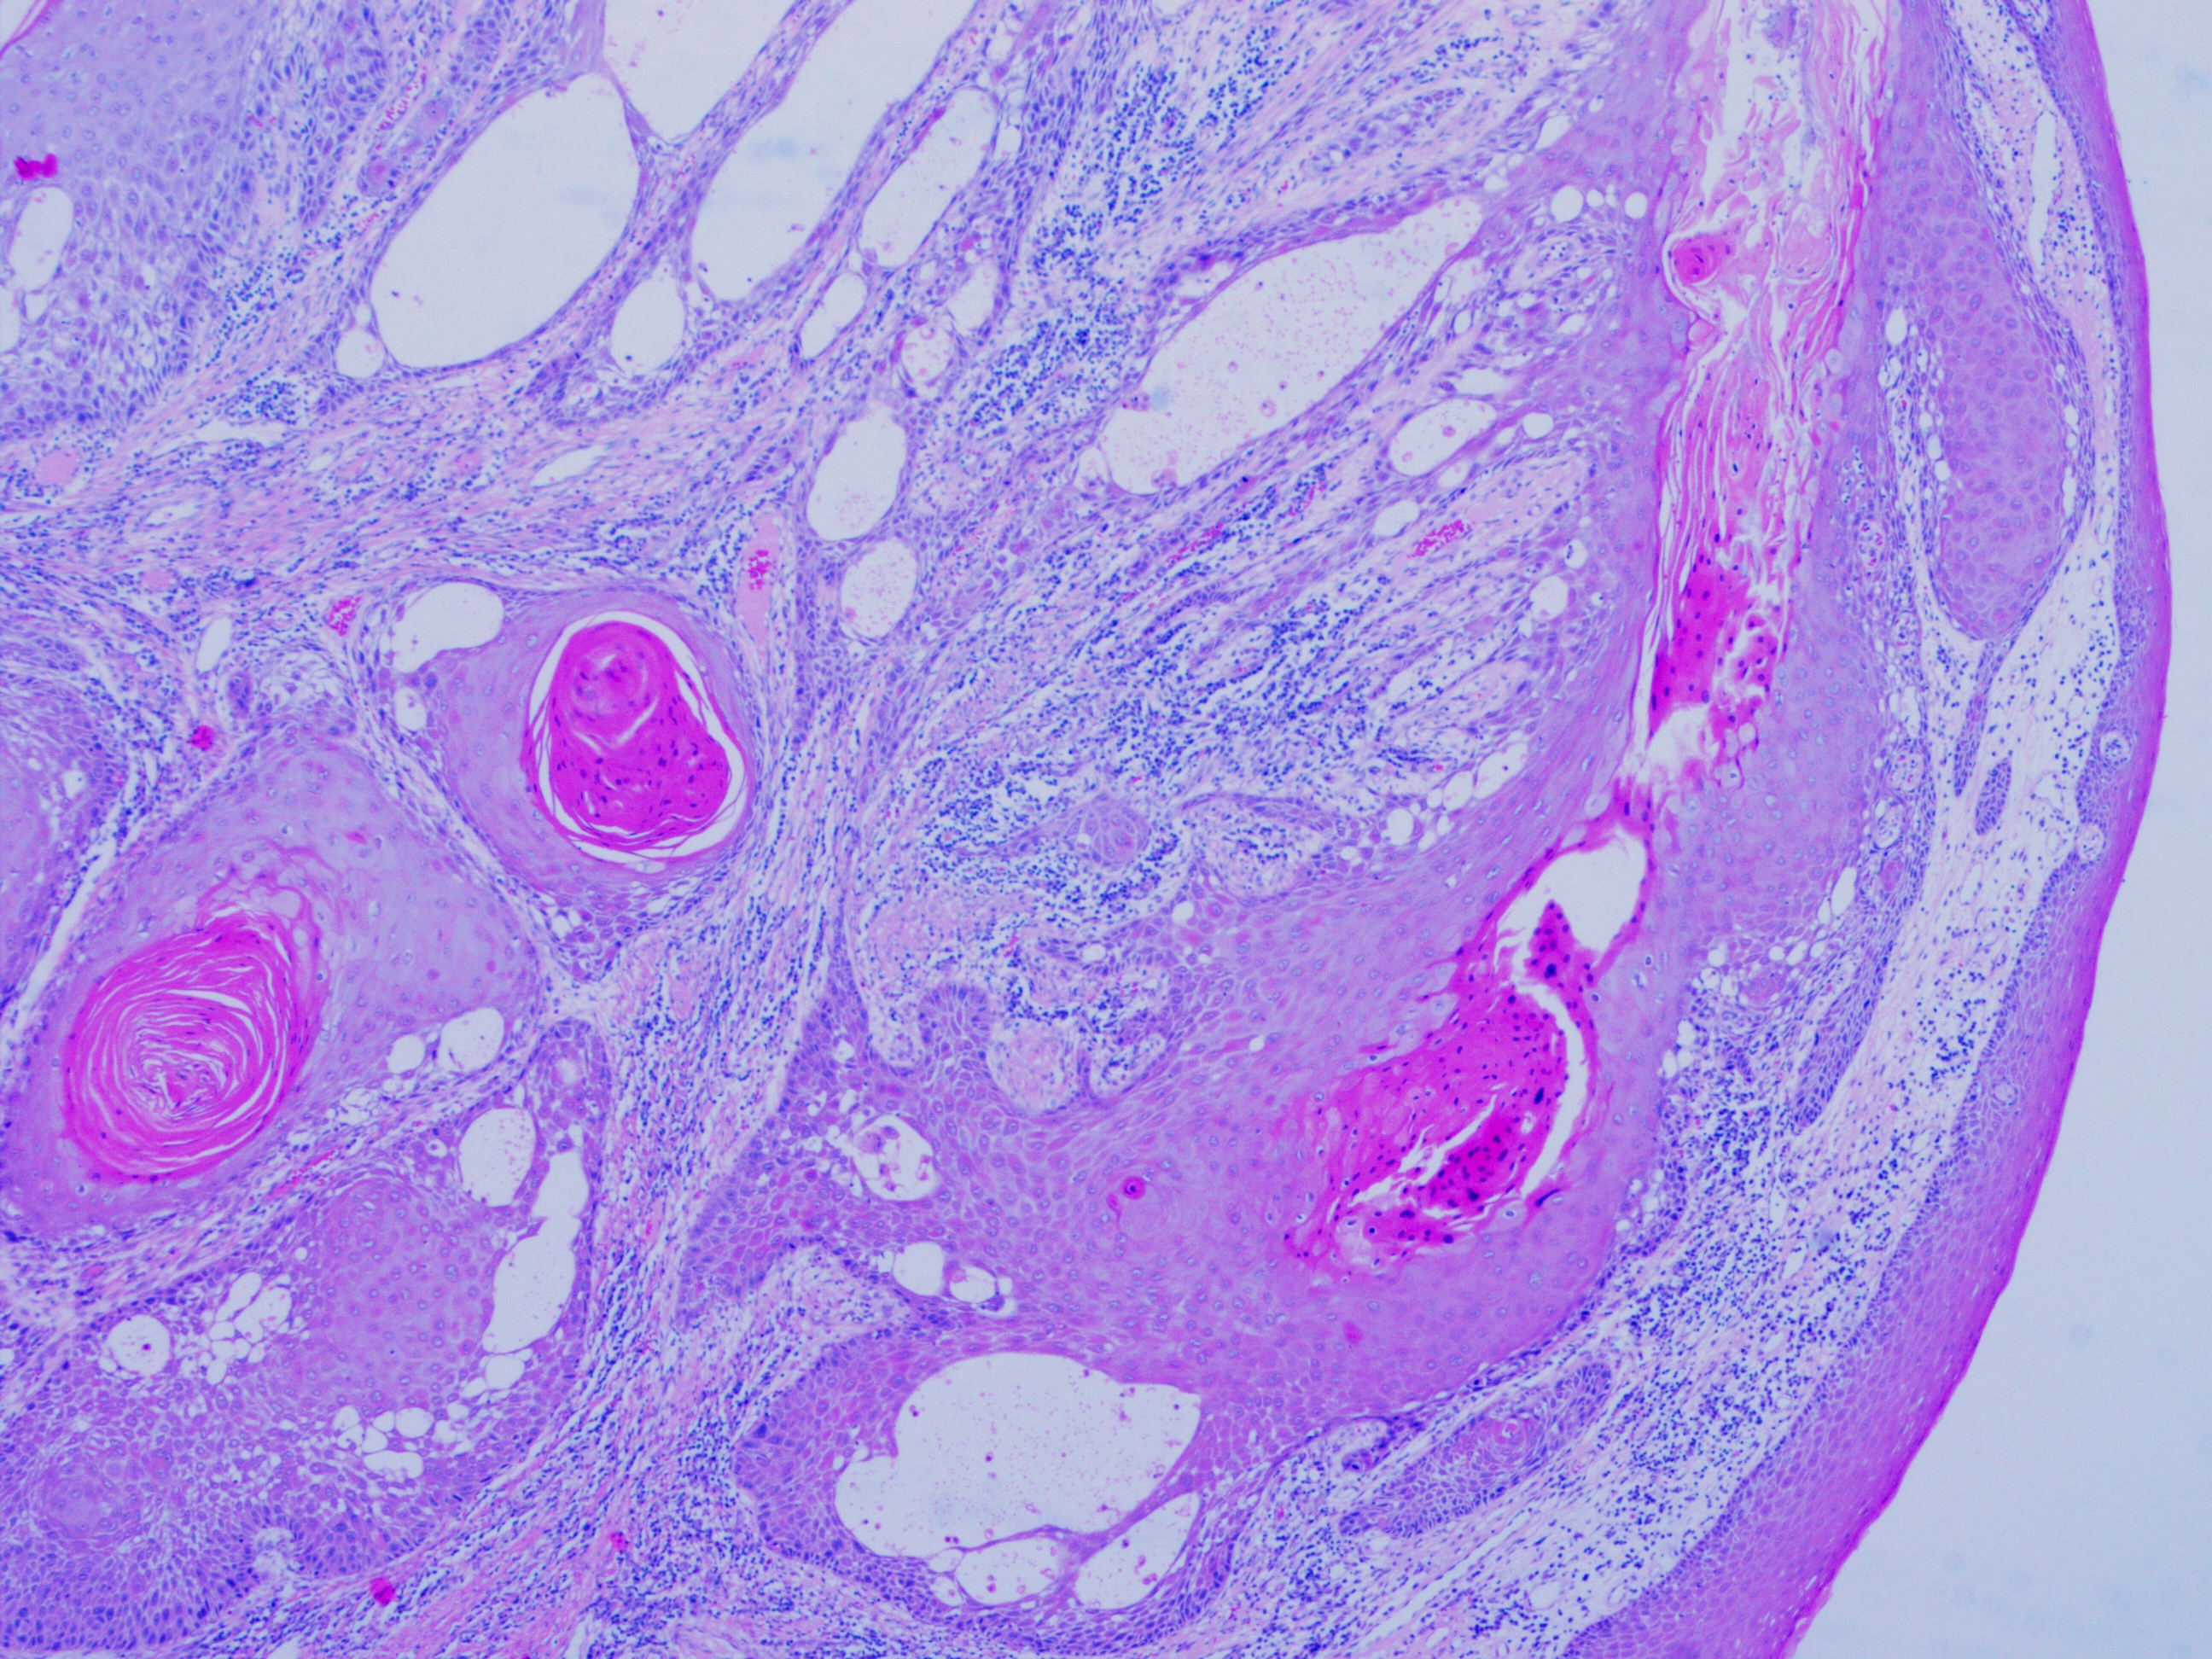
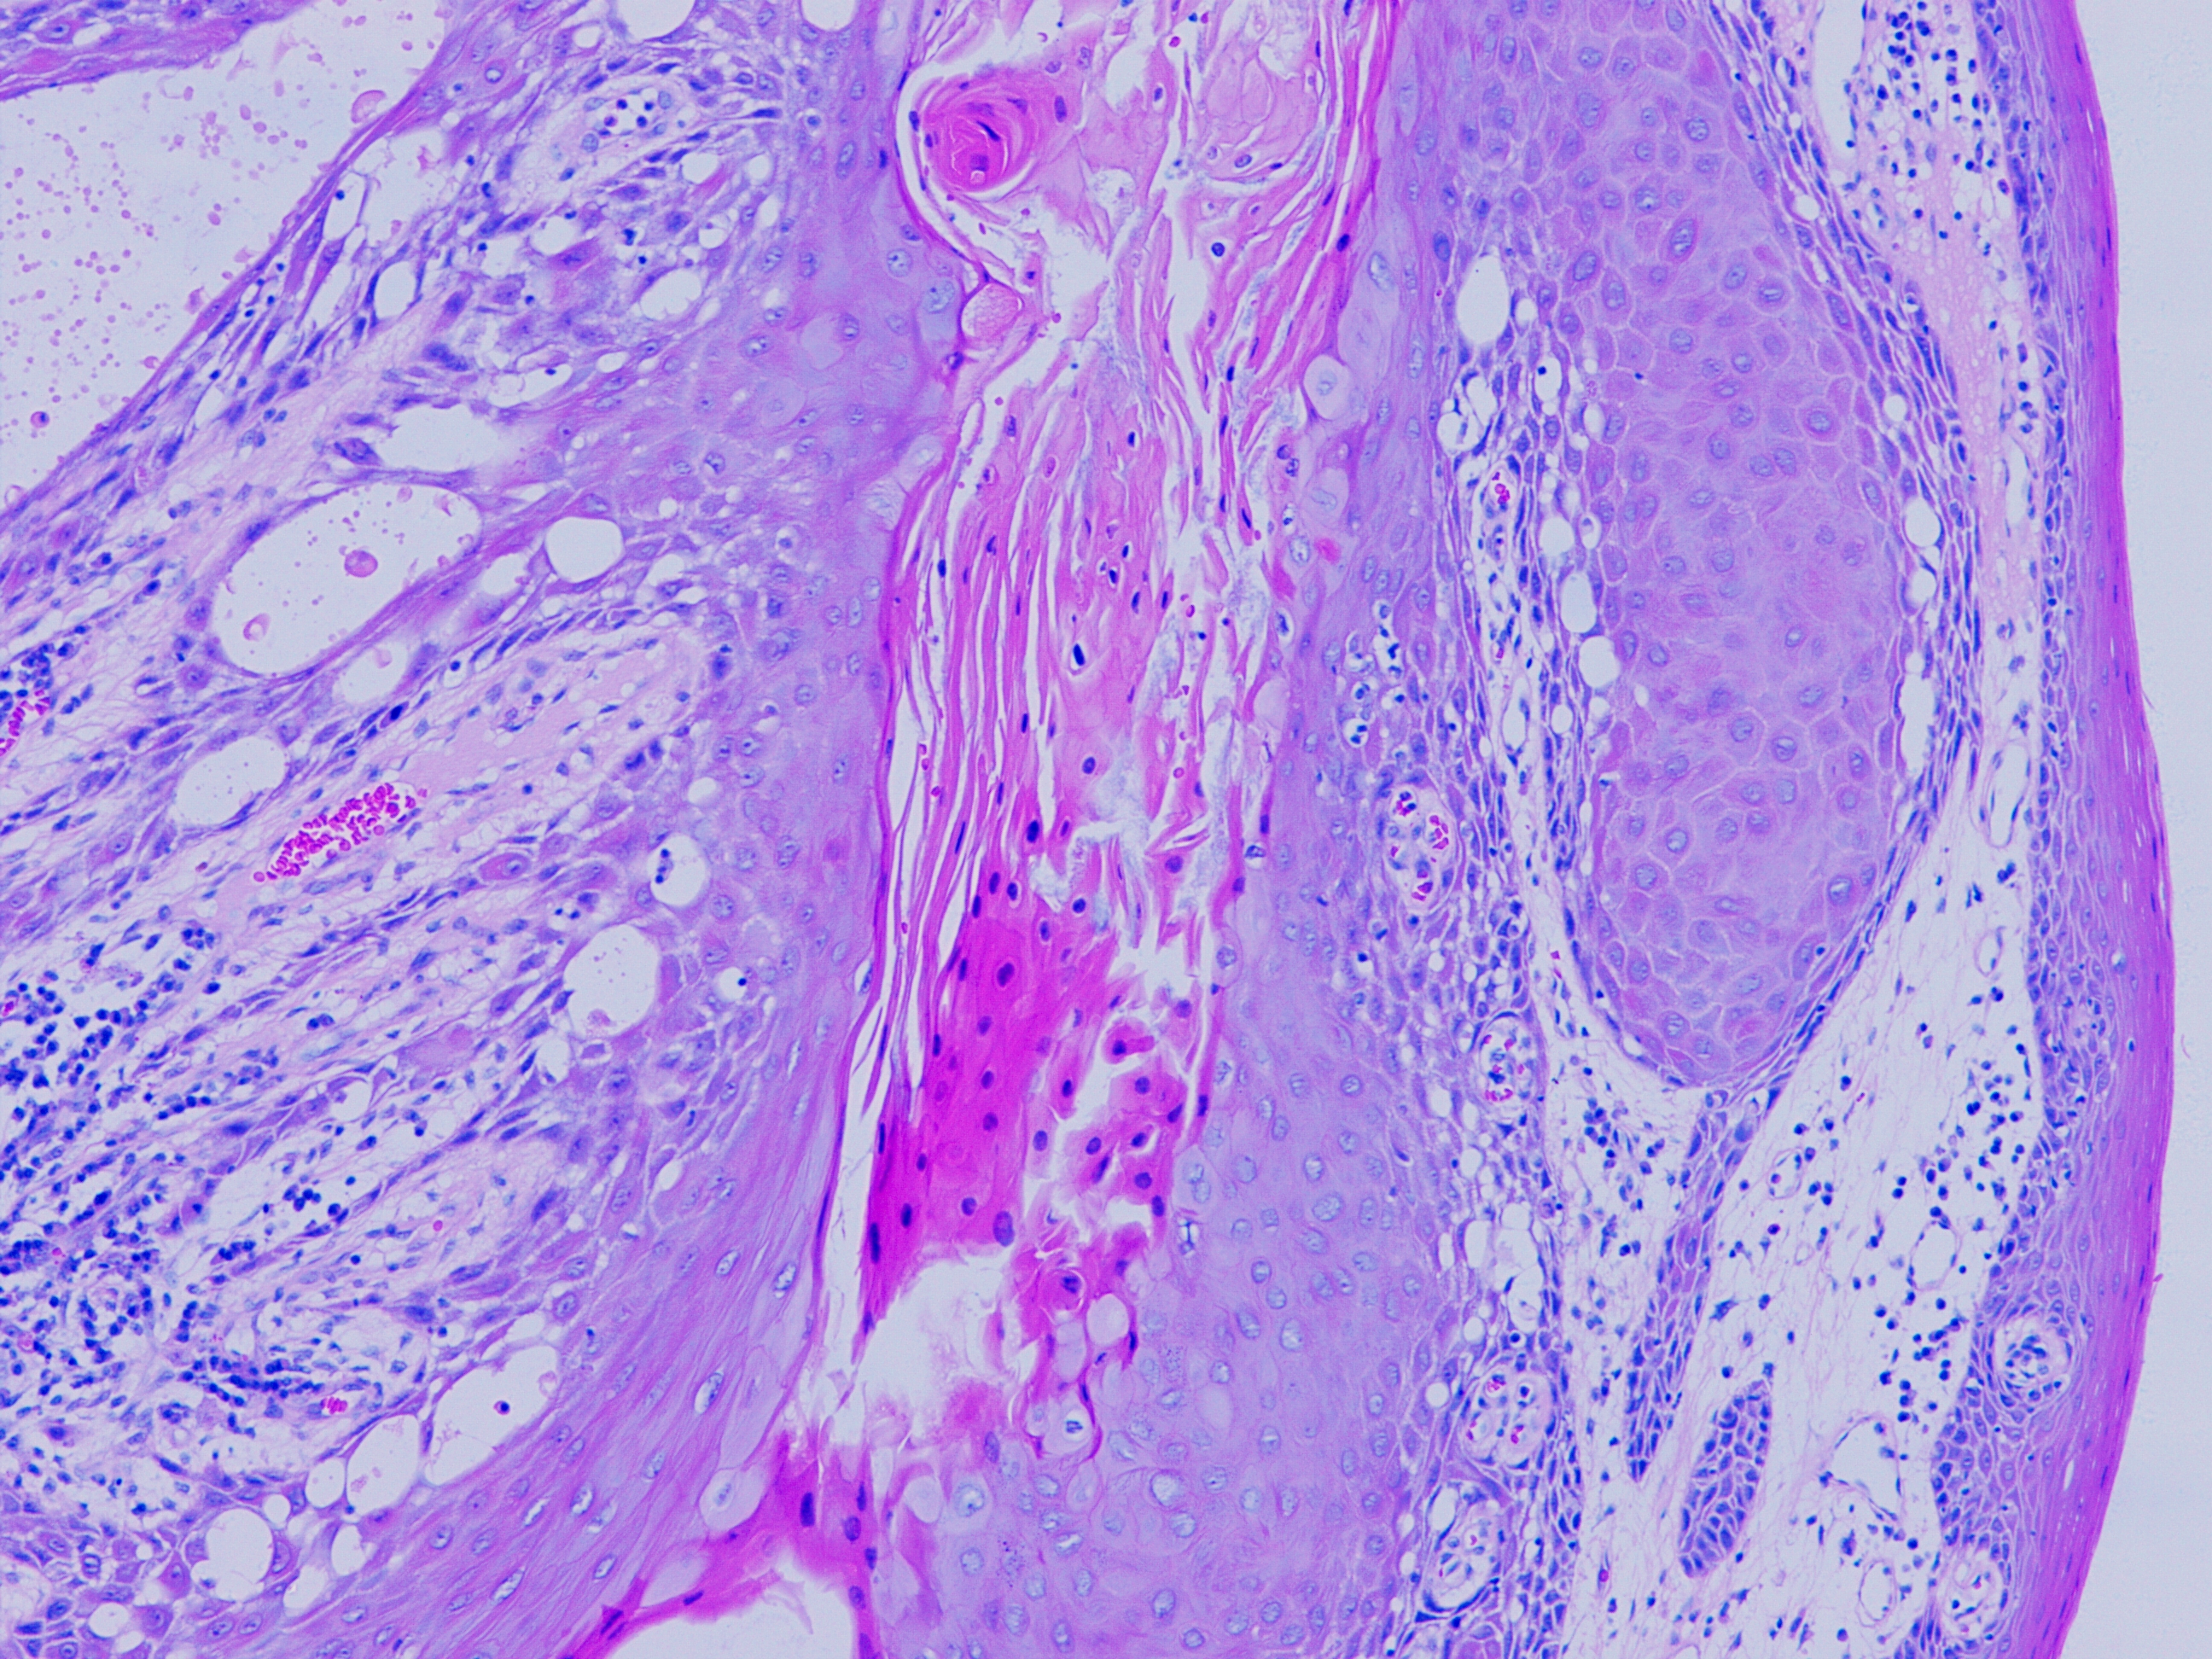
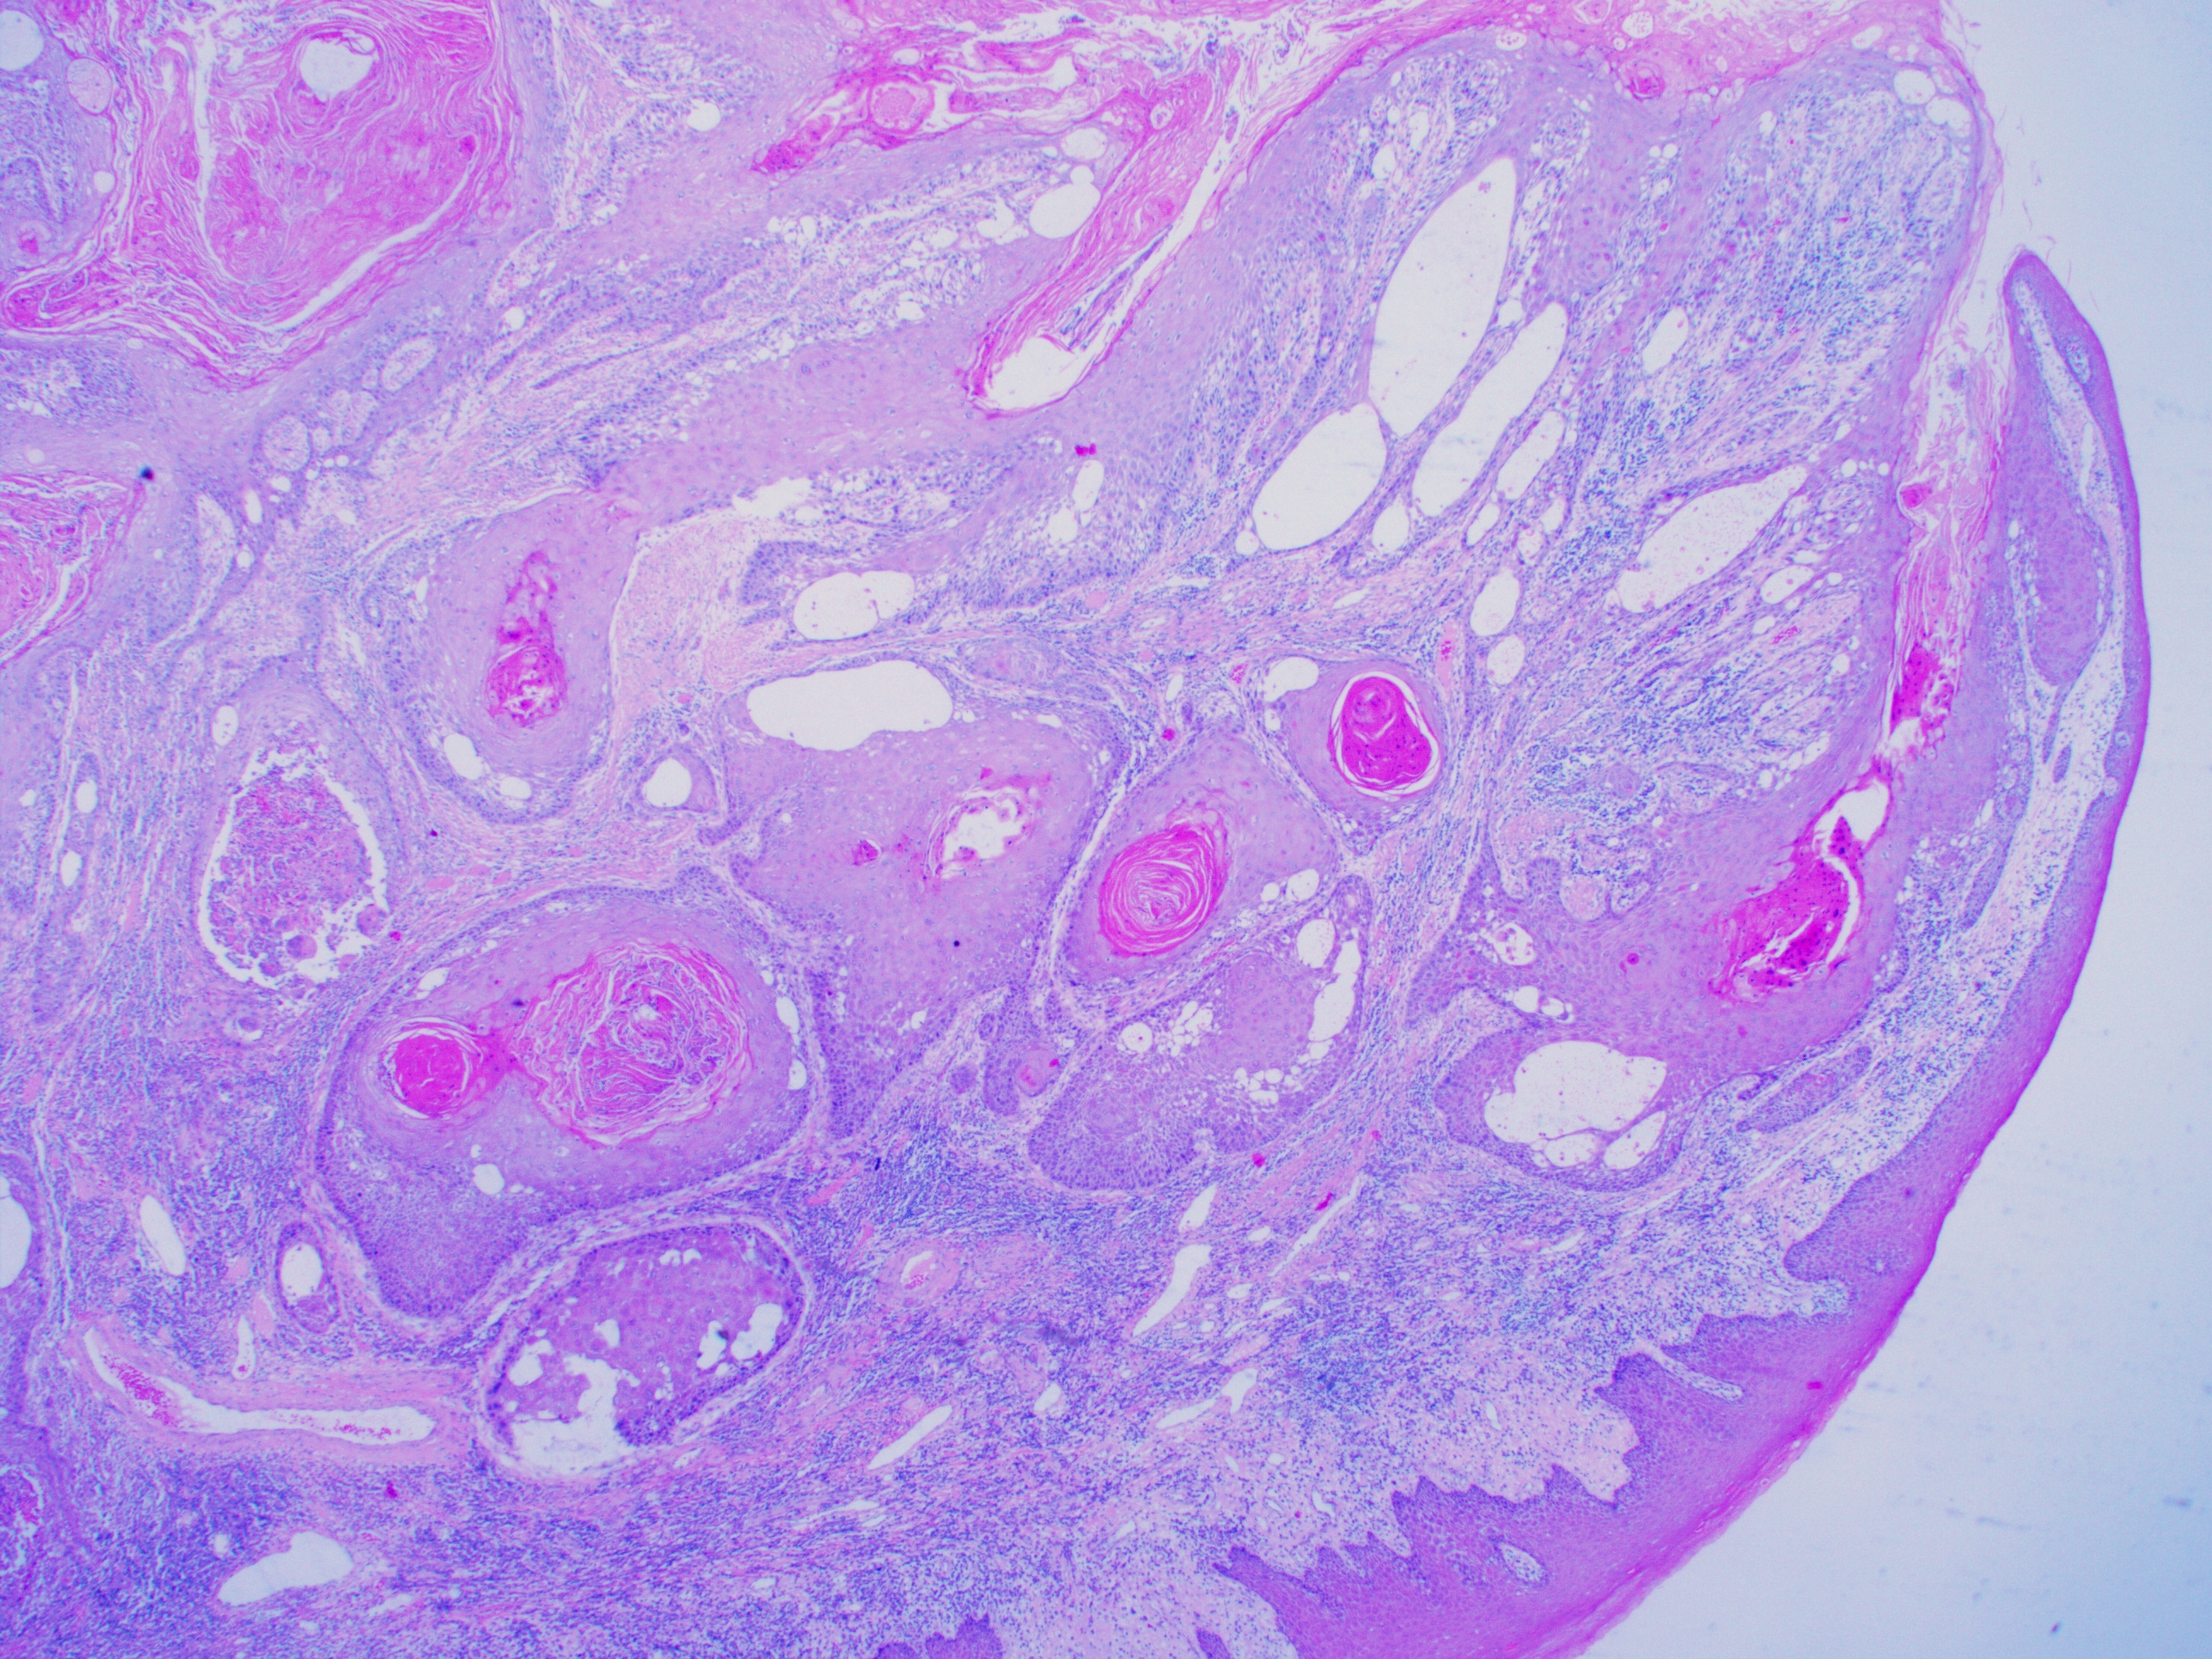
Paraffin section from the tongue, H&E: three microscope photos from the lesion at ×40, ×100 and ×20, in that order.
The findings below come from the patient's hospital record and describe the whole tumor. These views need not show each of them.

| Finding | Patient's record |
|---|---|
| Diagnosis | oral squamous cell carcinoma |
| Histologic grade | well differentiated |
| Perineural invasion (PNI) | not recorded |
| Intravascular tumor emboli | not recorded |
| Lymph node metastasis | not recorded |
| Resection margin | negative |